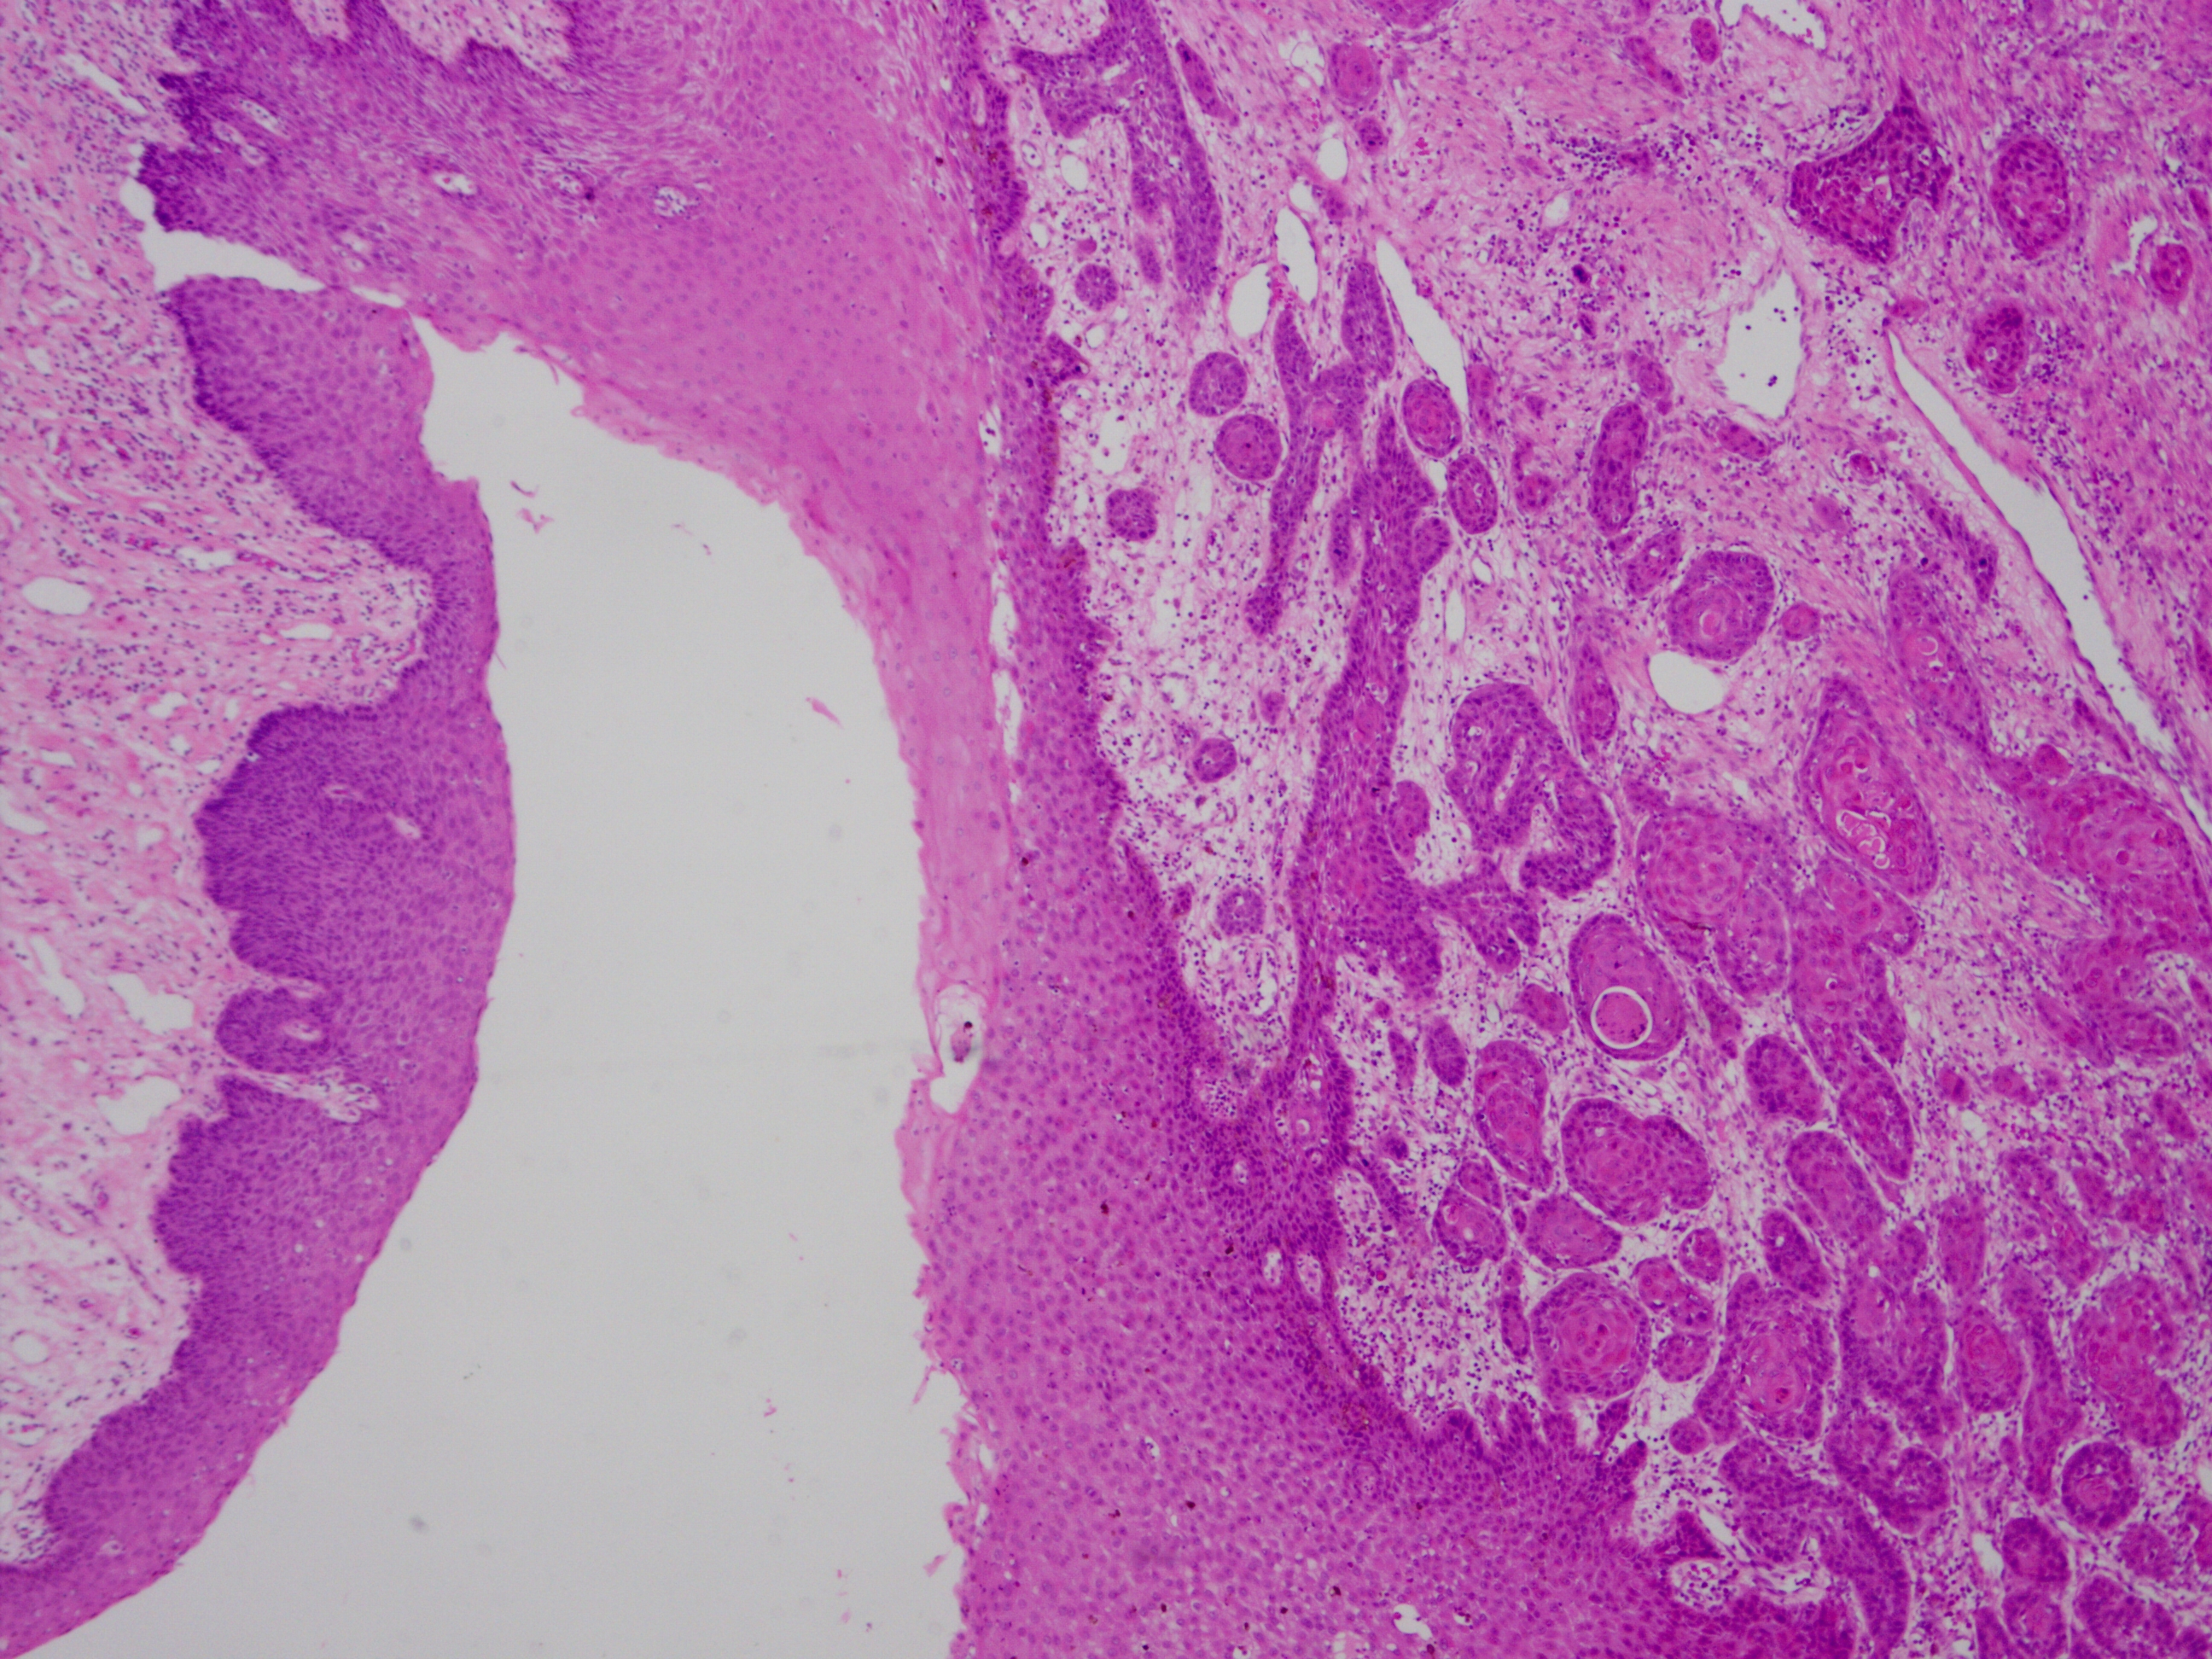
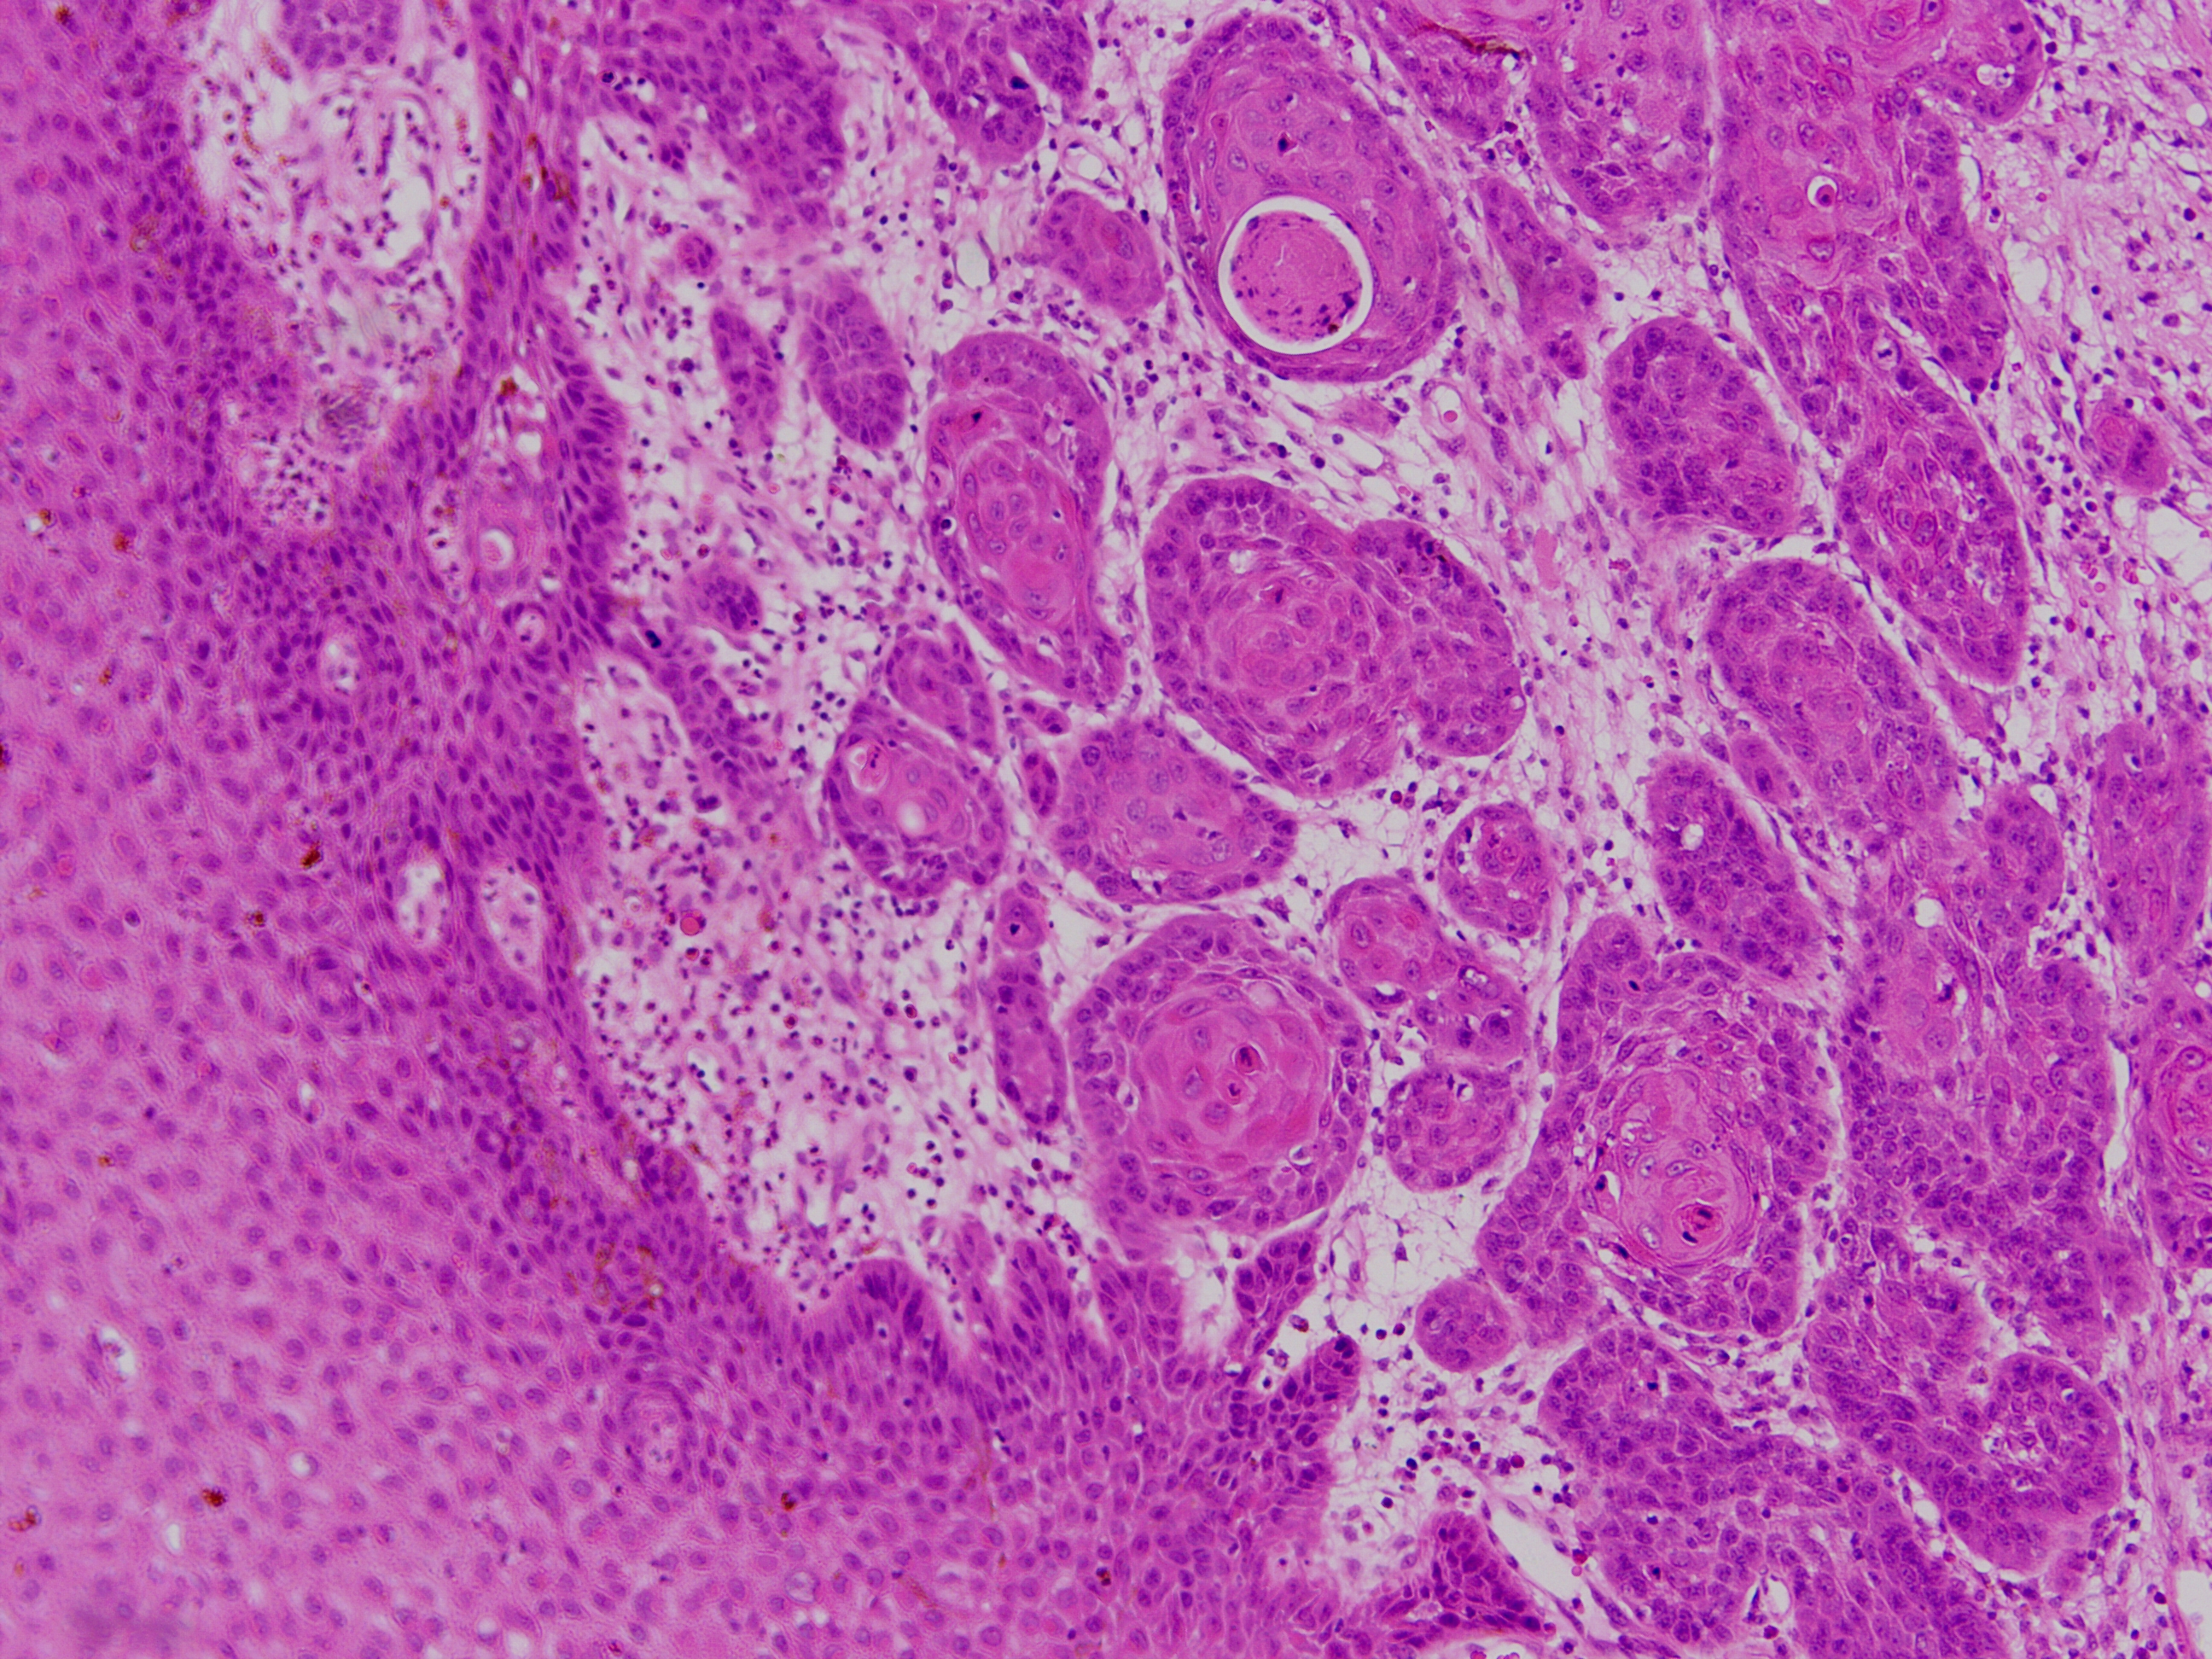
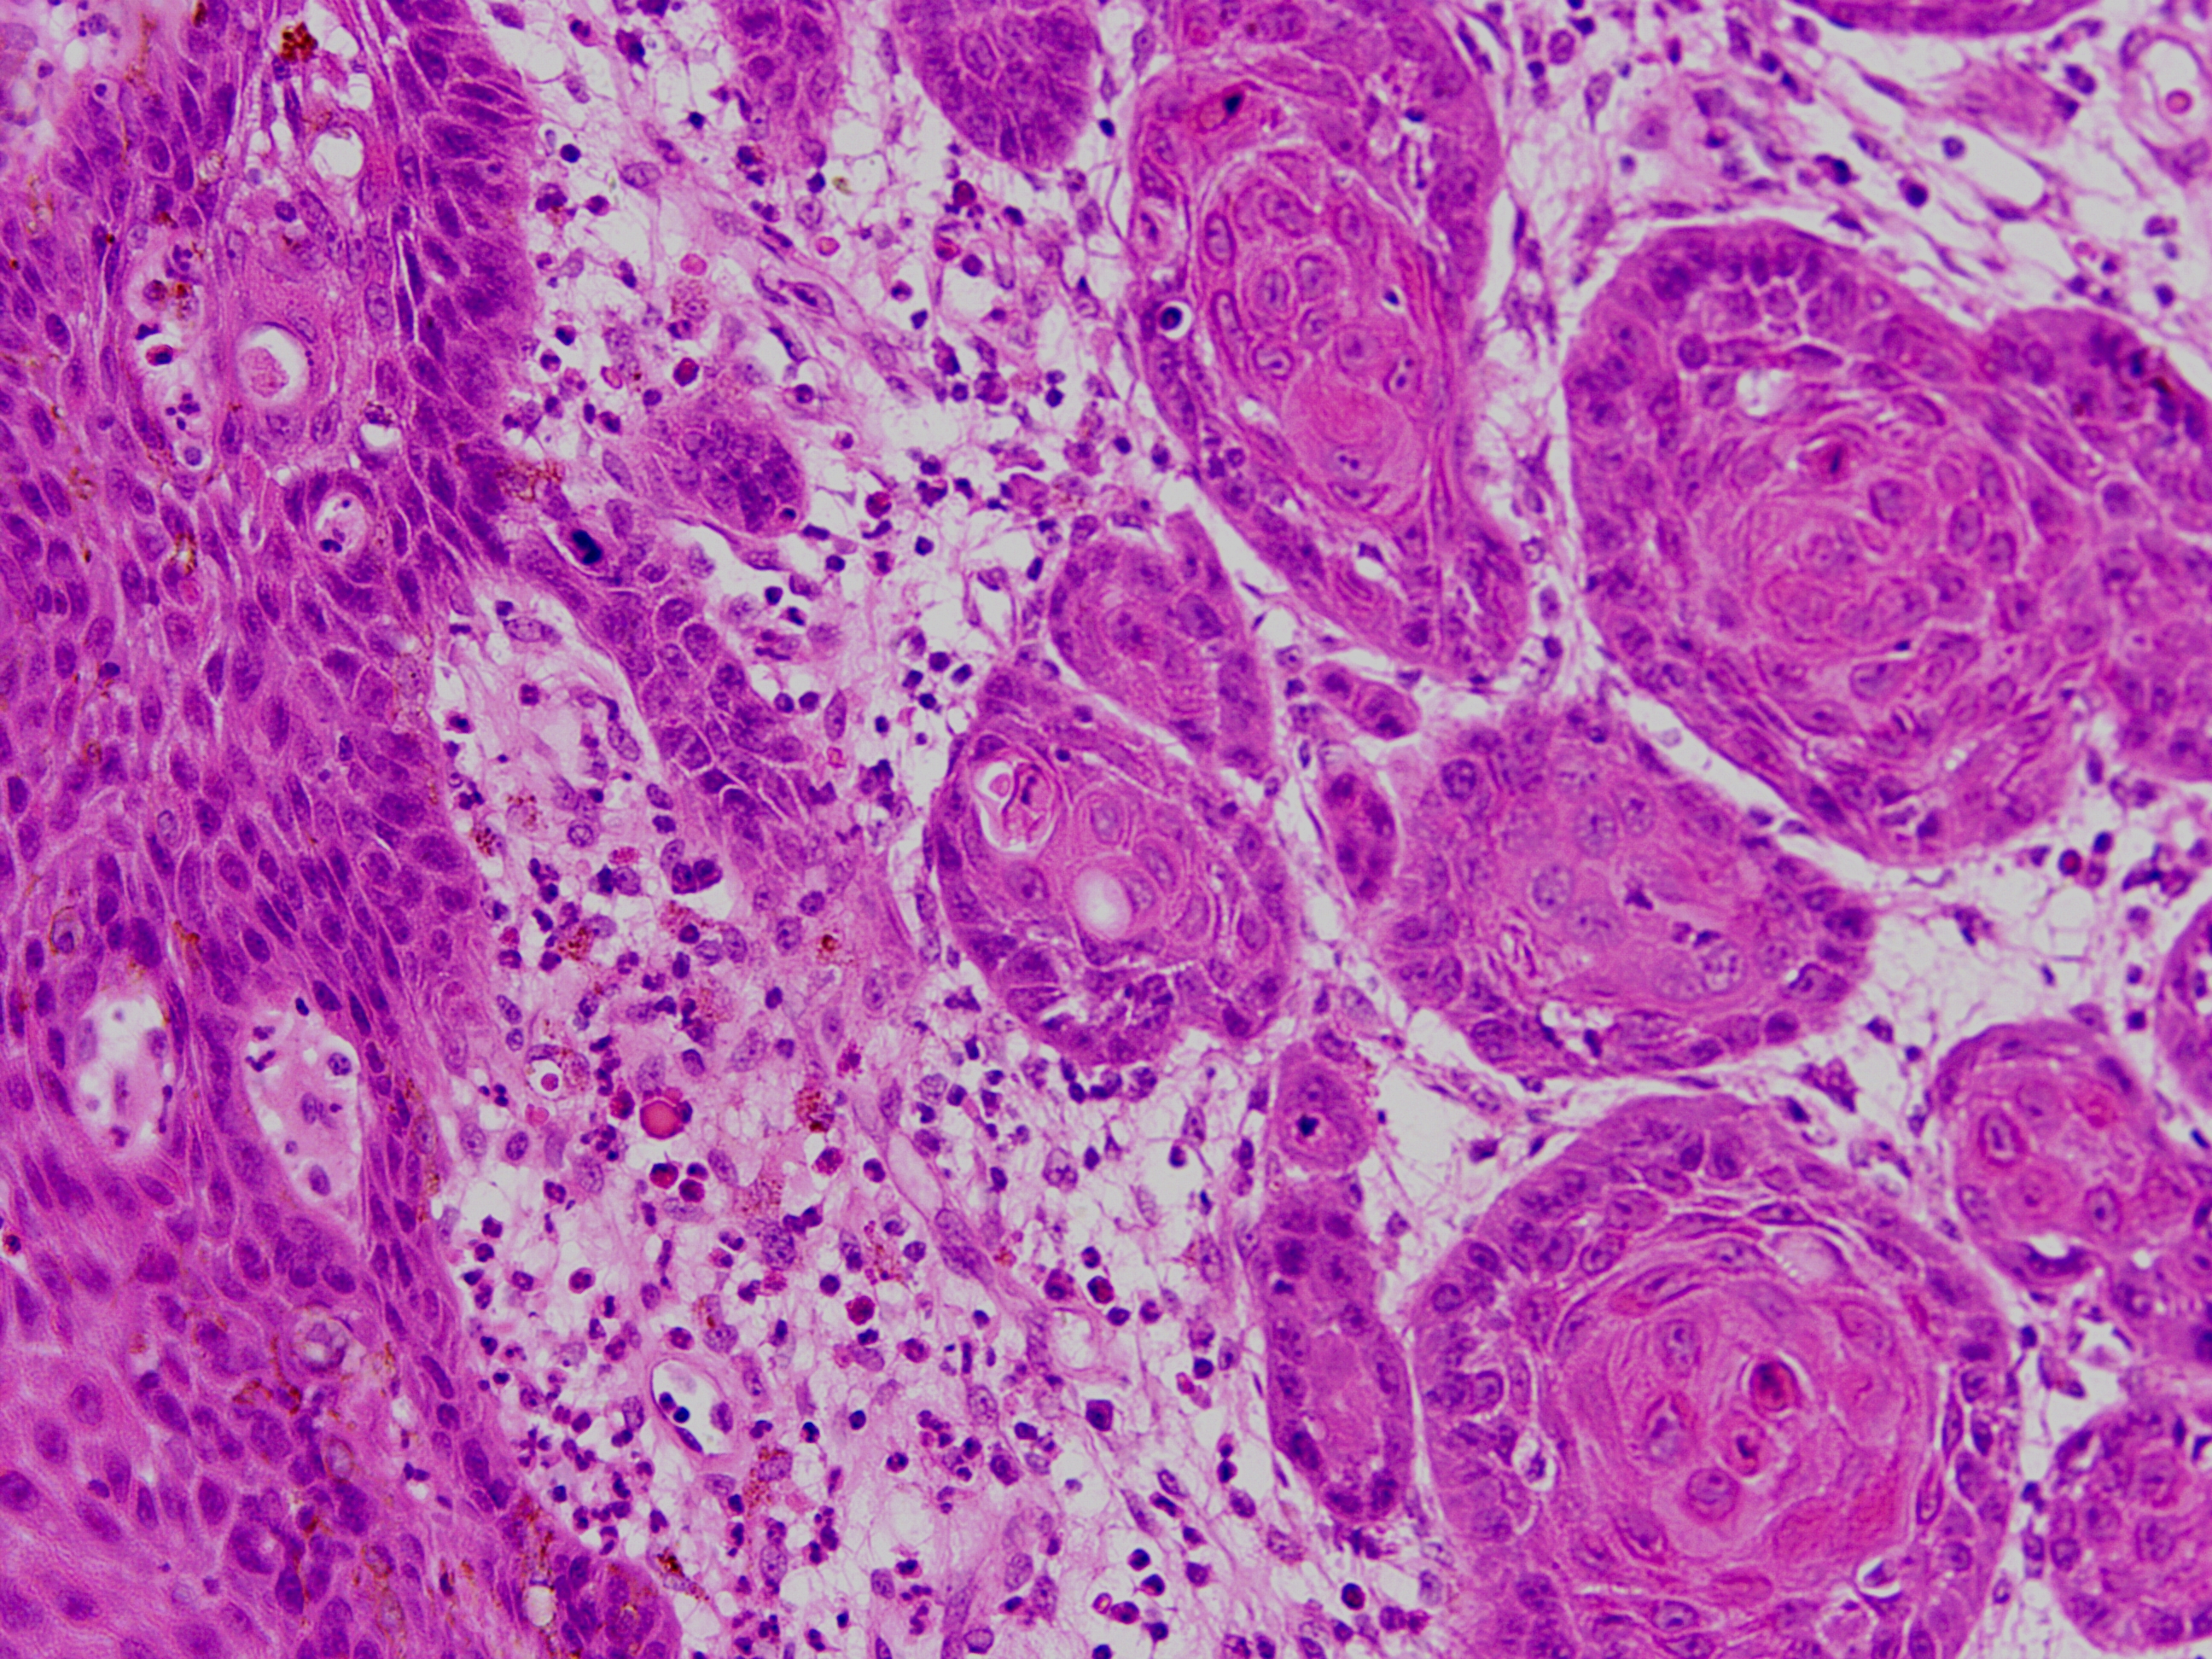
H&E-stained tissue from a patient who had surgery for a lesion of the tongue. The photos show the lesion at total magnifications of 40×, 100× and 200×, in that order.
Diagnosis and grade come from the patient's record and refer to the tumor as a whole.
Pathology gave a diagnosis of squamous cell carcinoma (SCC), moderately differentiated.